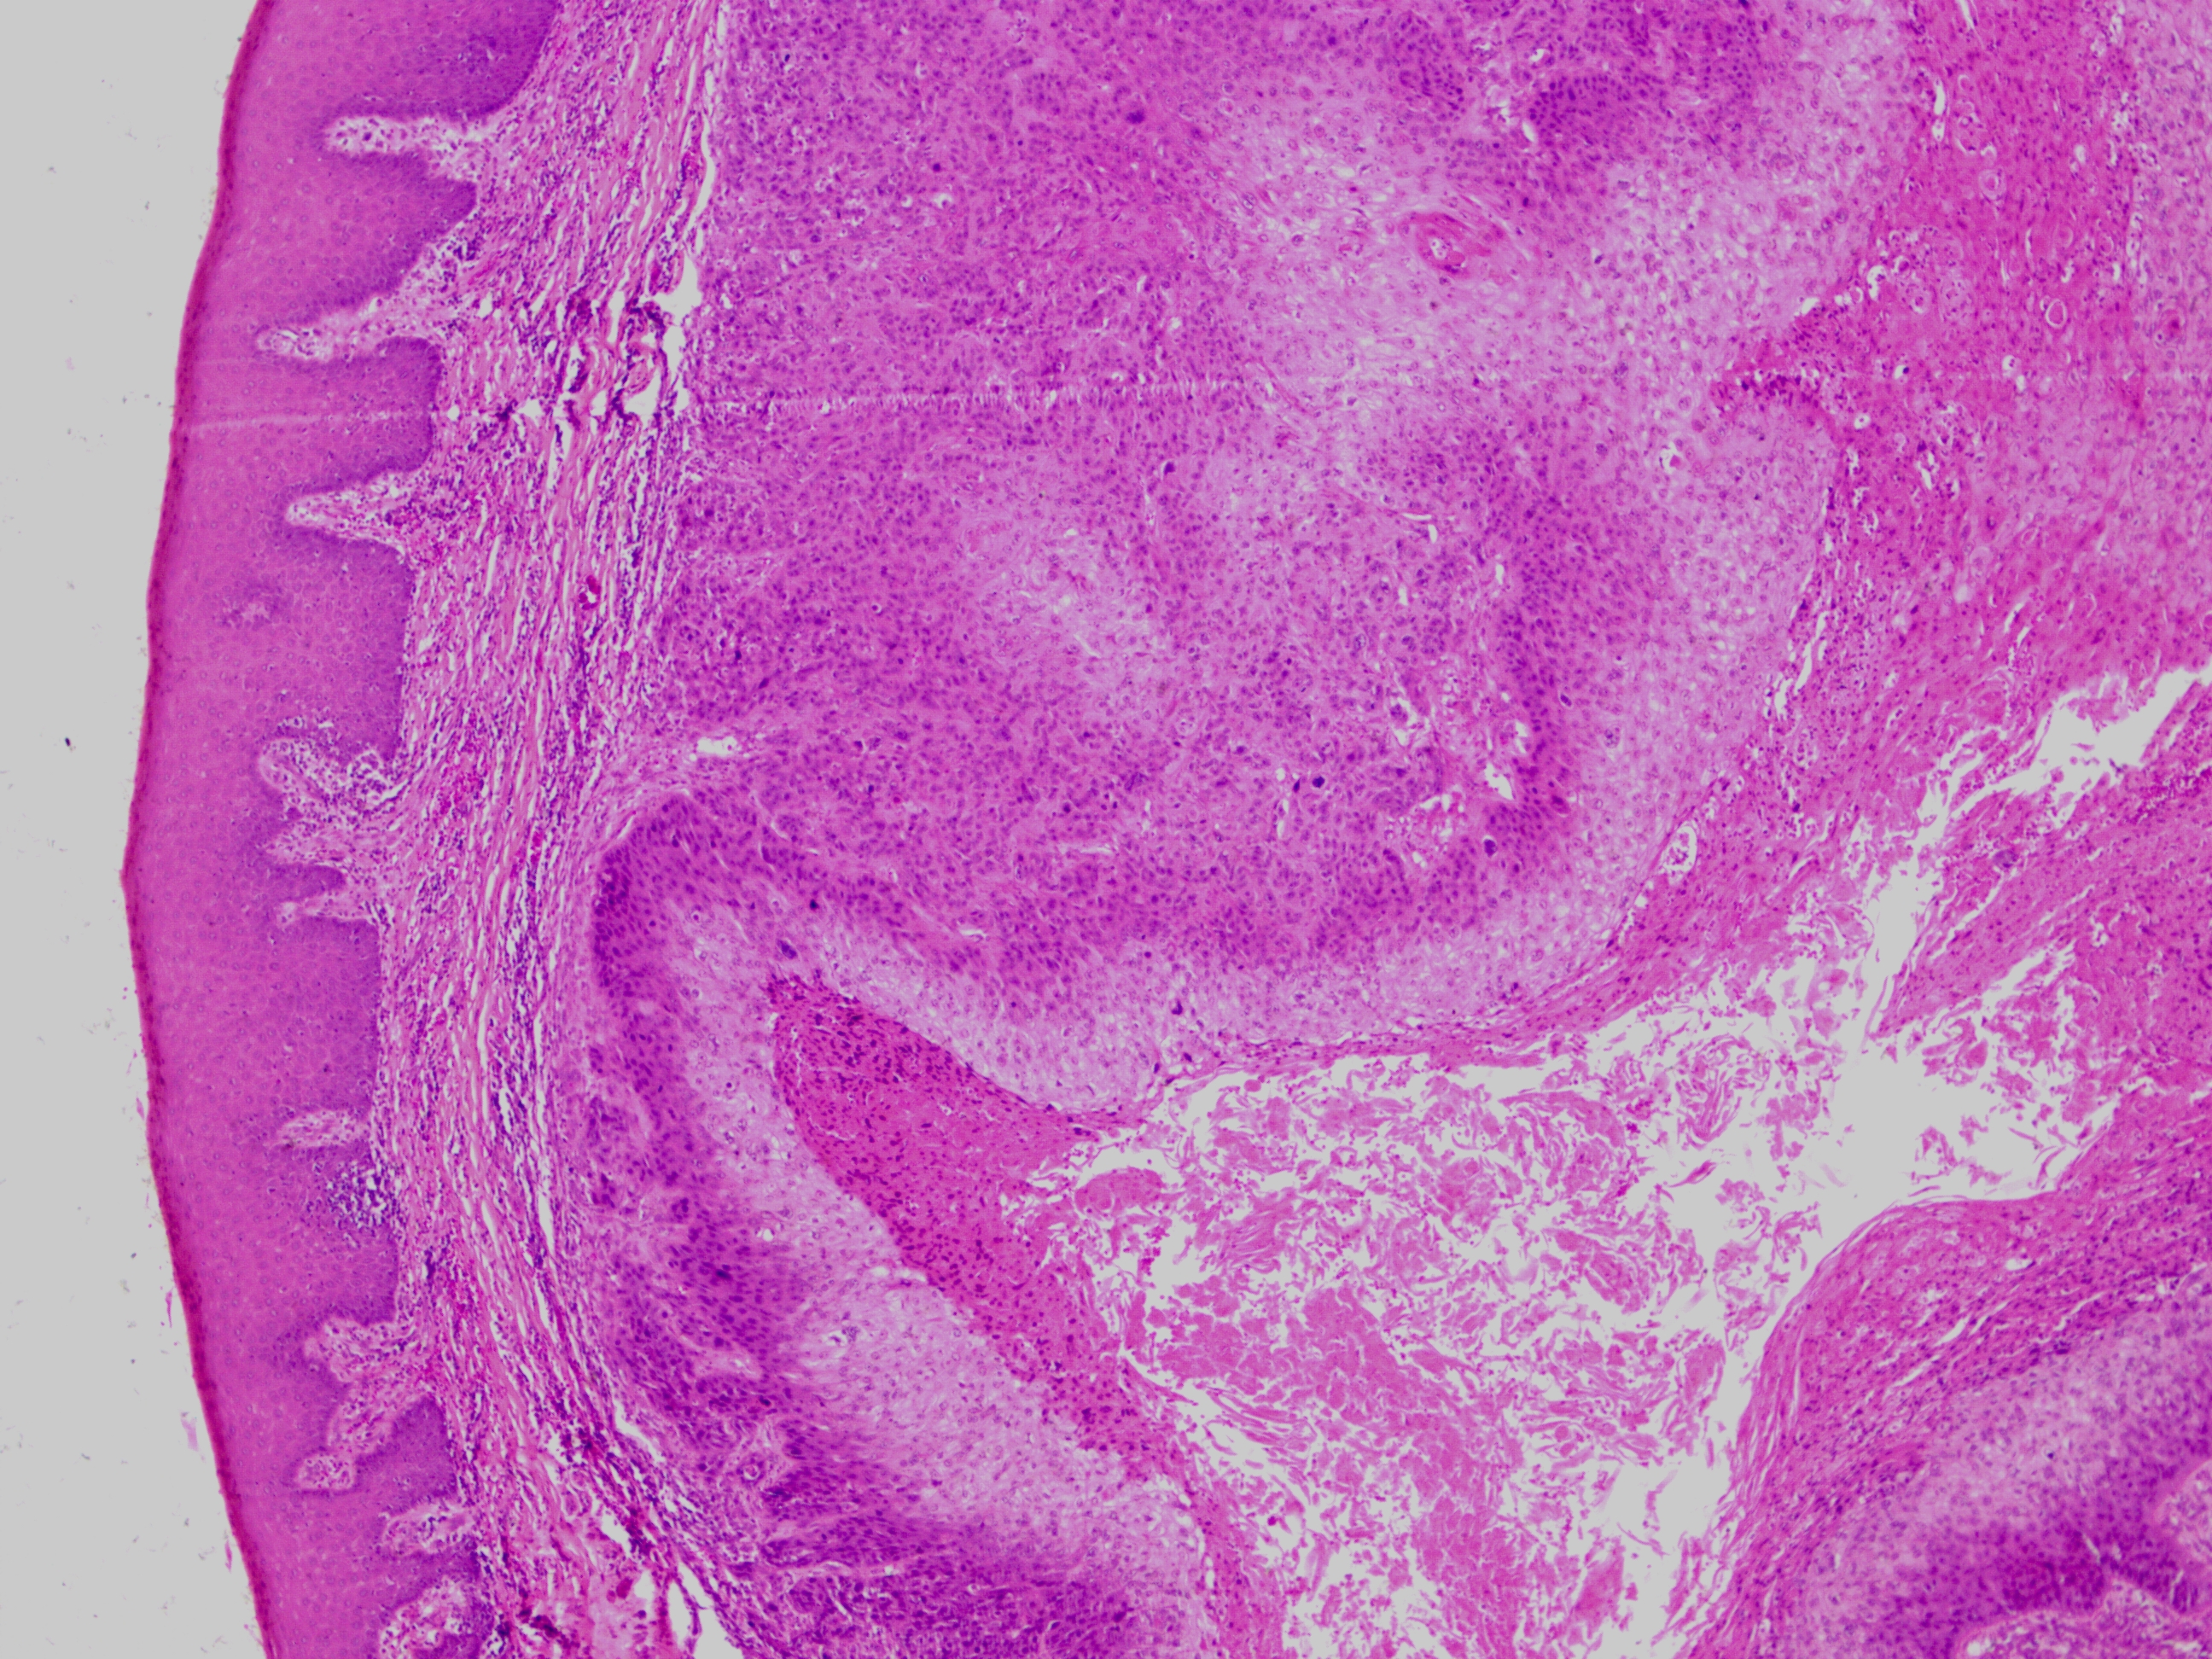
View 1: original magnification x40.
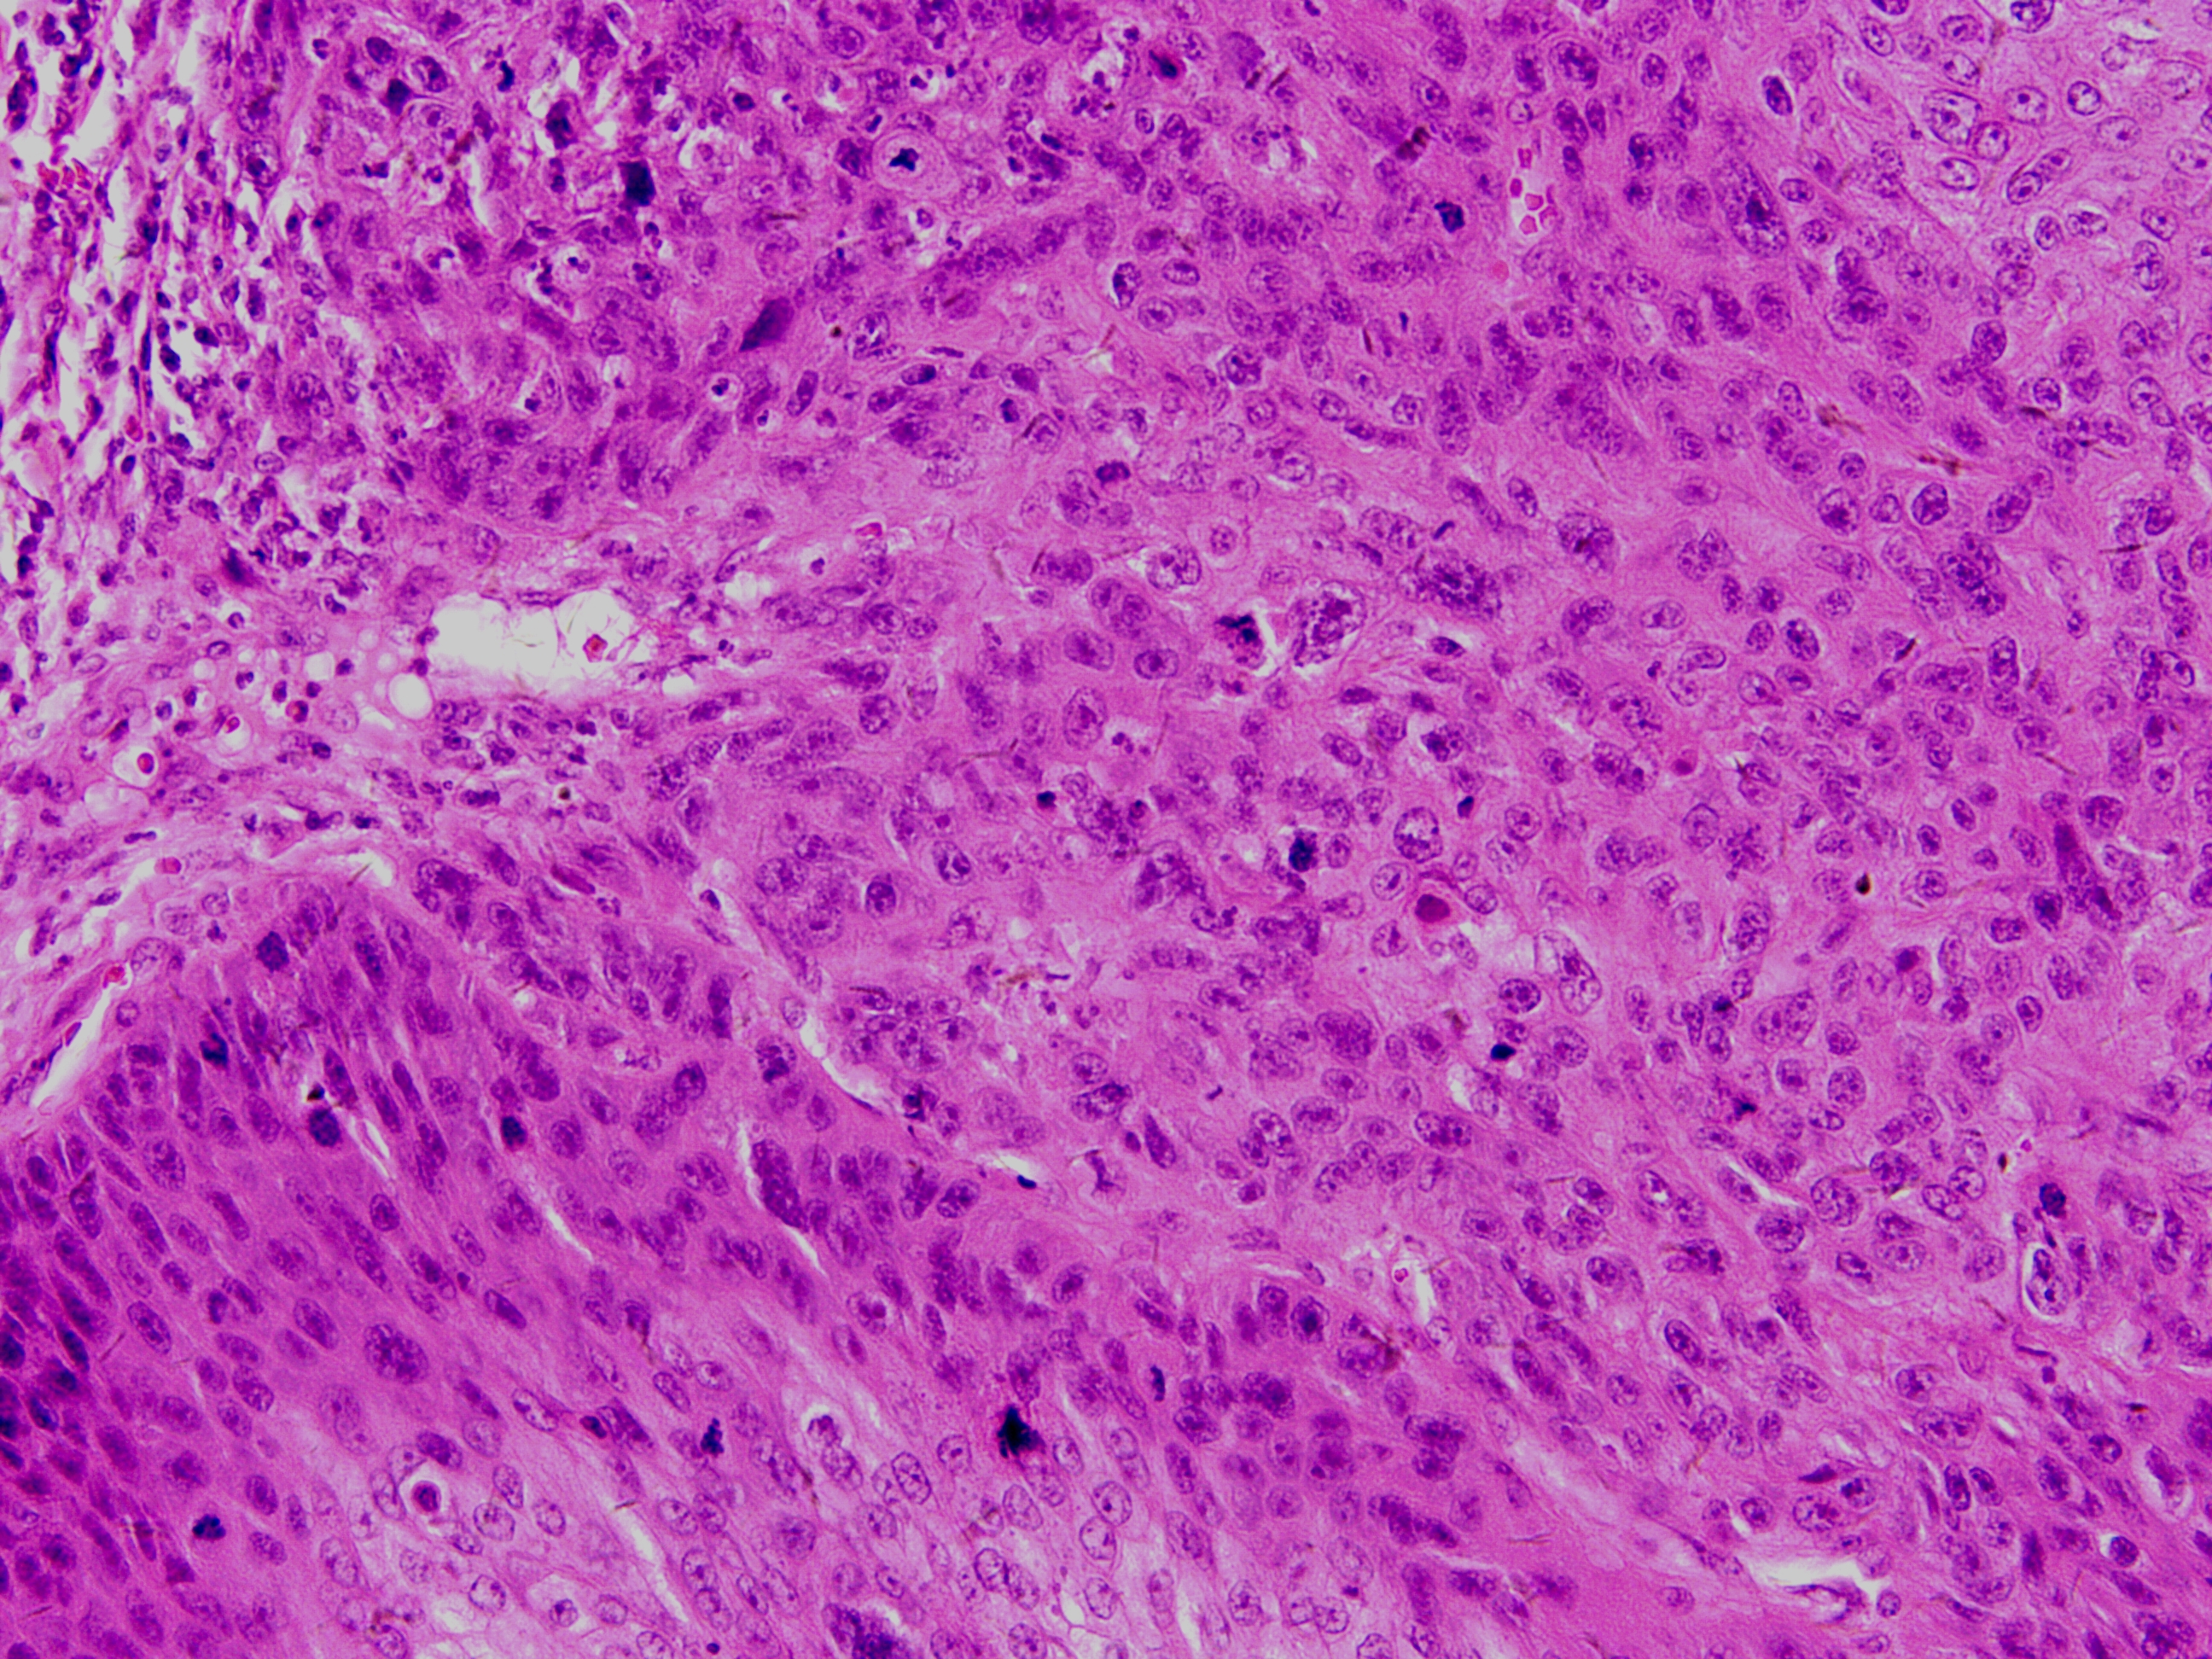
View 2: original magnification x200.
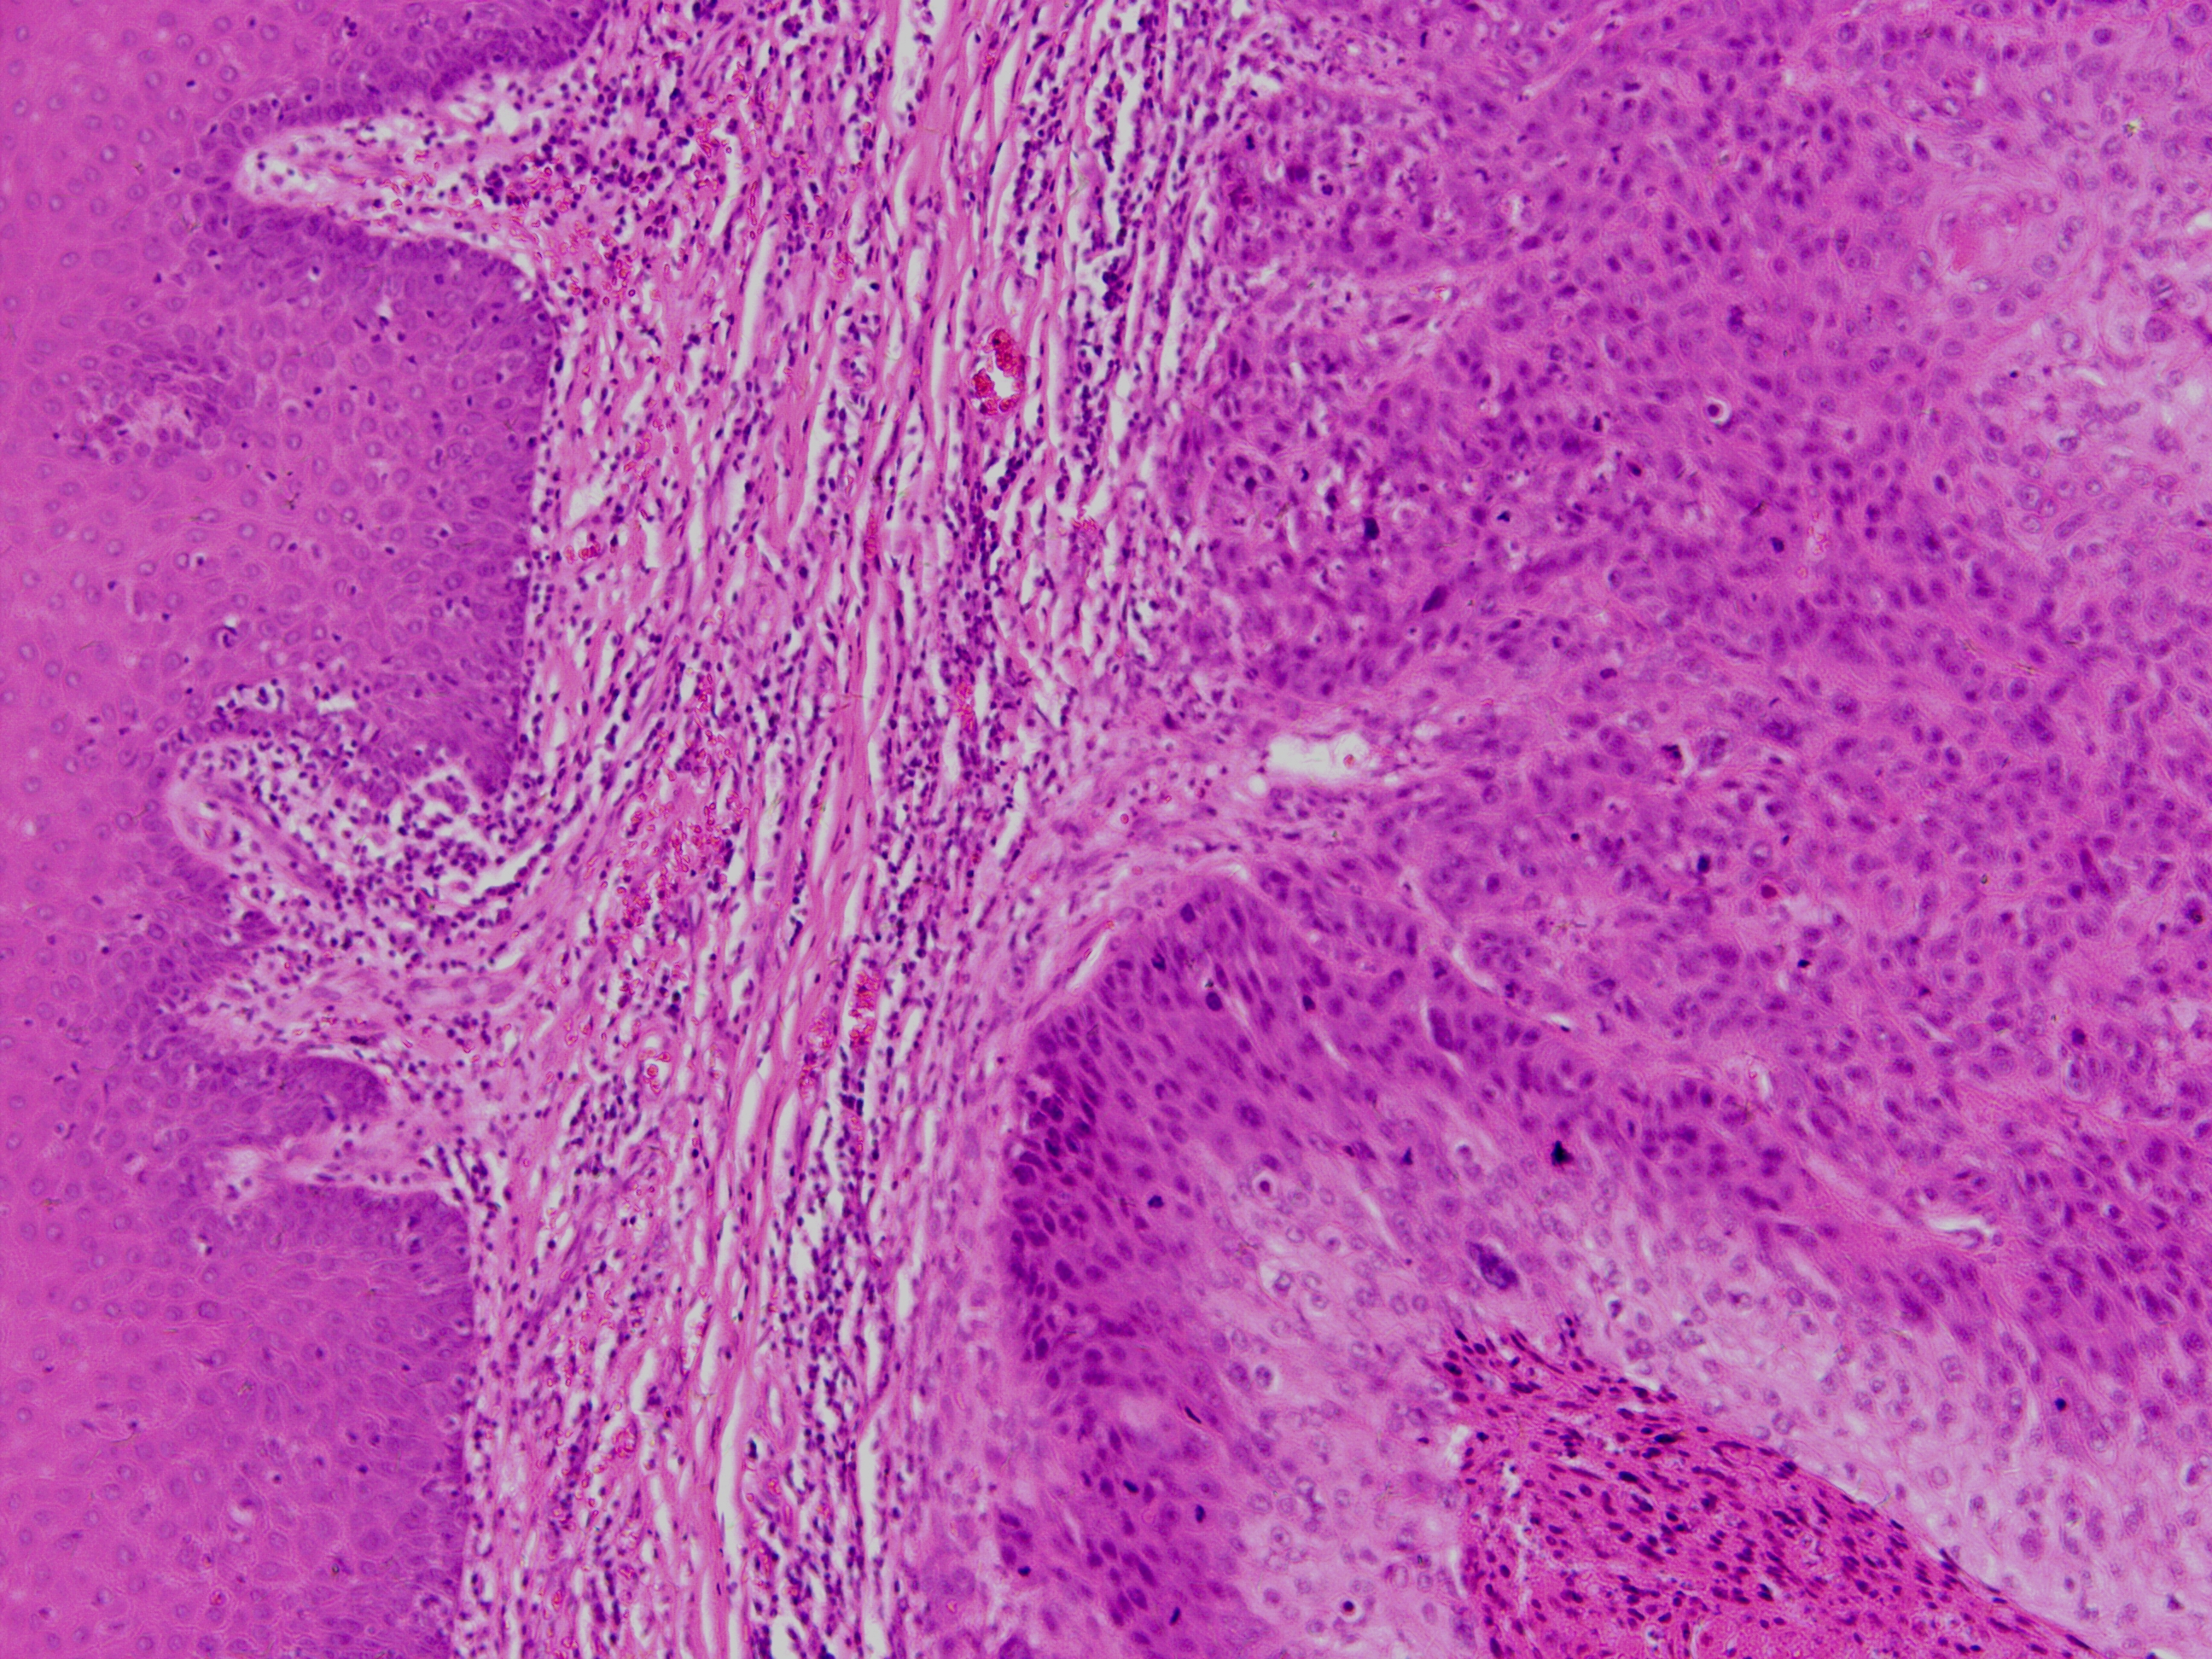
View 3: original magnification x100.
Light microscopy, hematoxylin and eosin stain, tissue from the gingiva or jaw. In view is the tumor.
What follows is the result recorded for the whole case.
The patient's tumor was reported as oral squamous cell carcinoma, moderately differentiated.